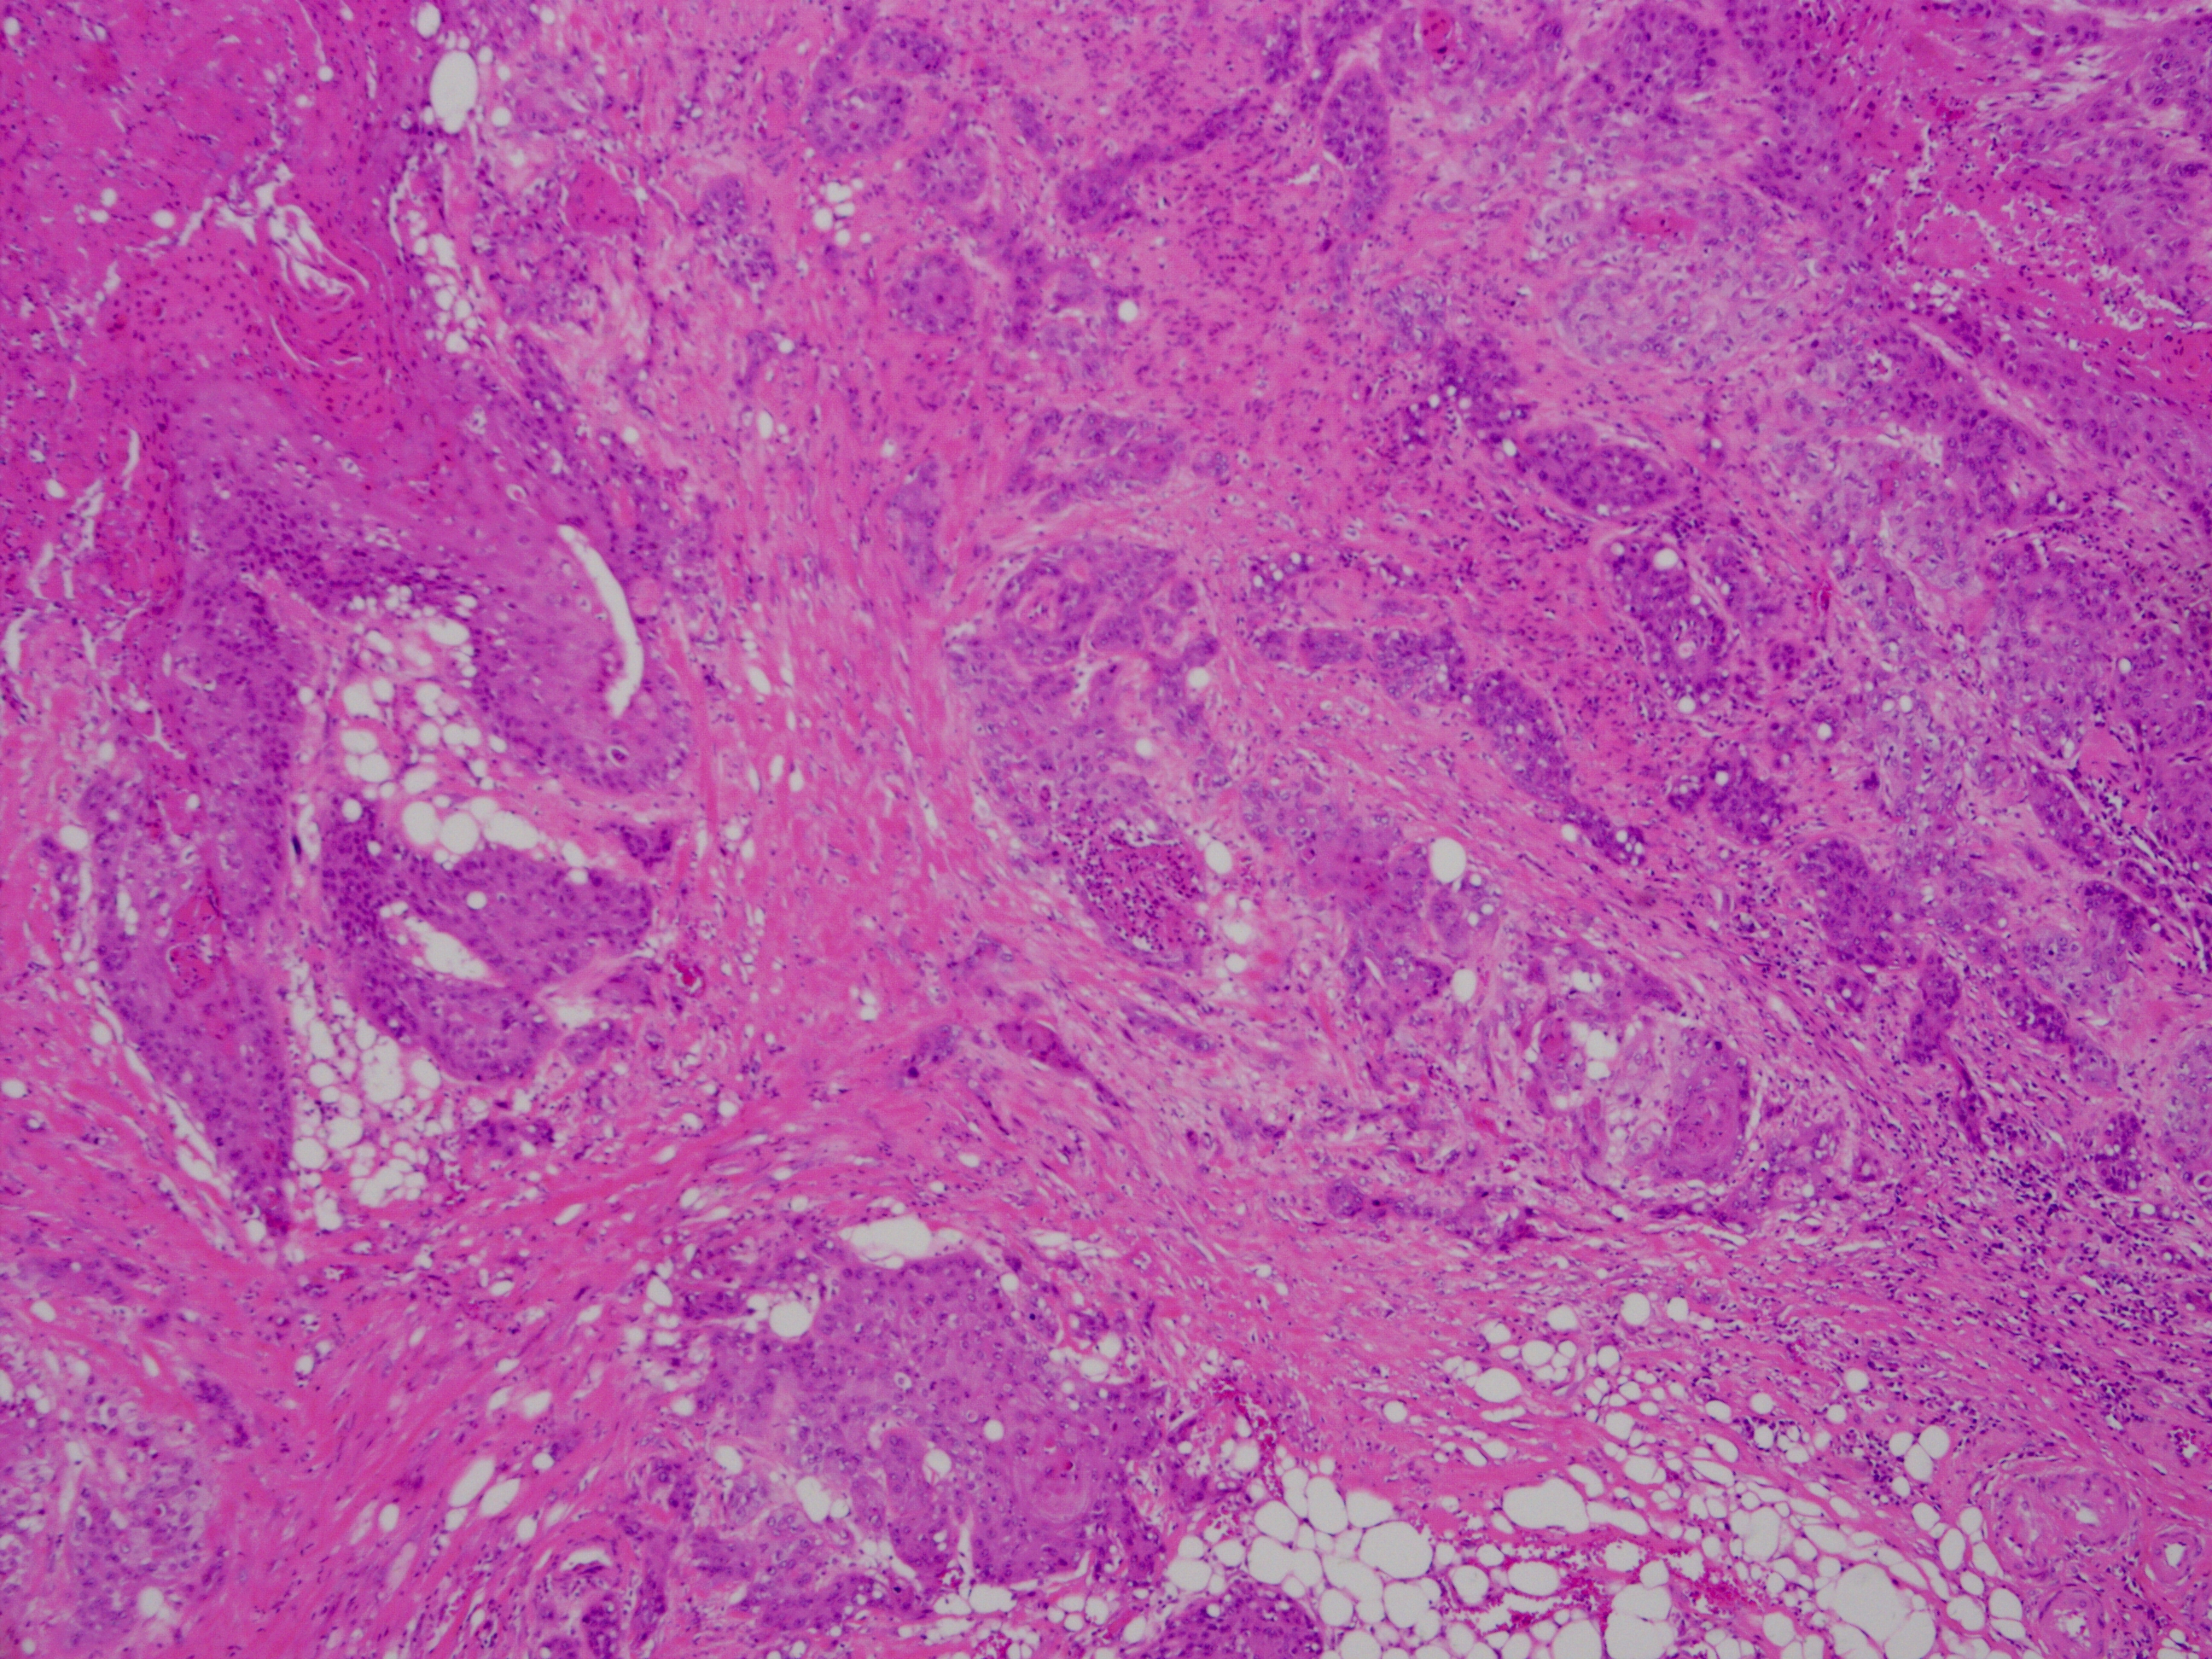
(H&E, ×40)
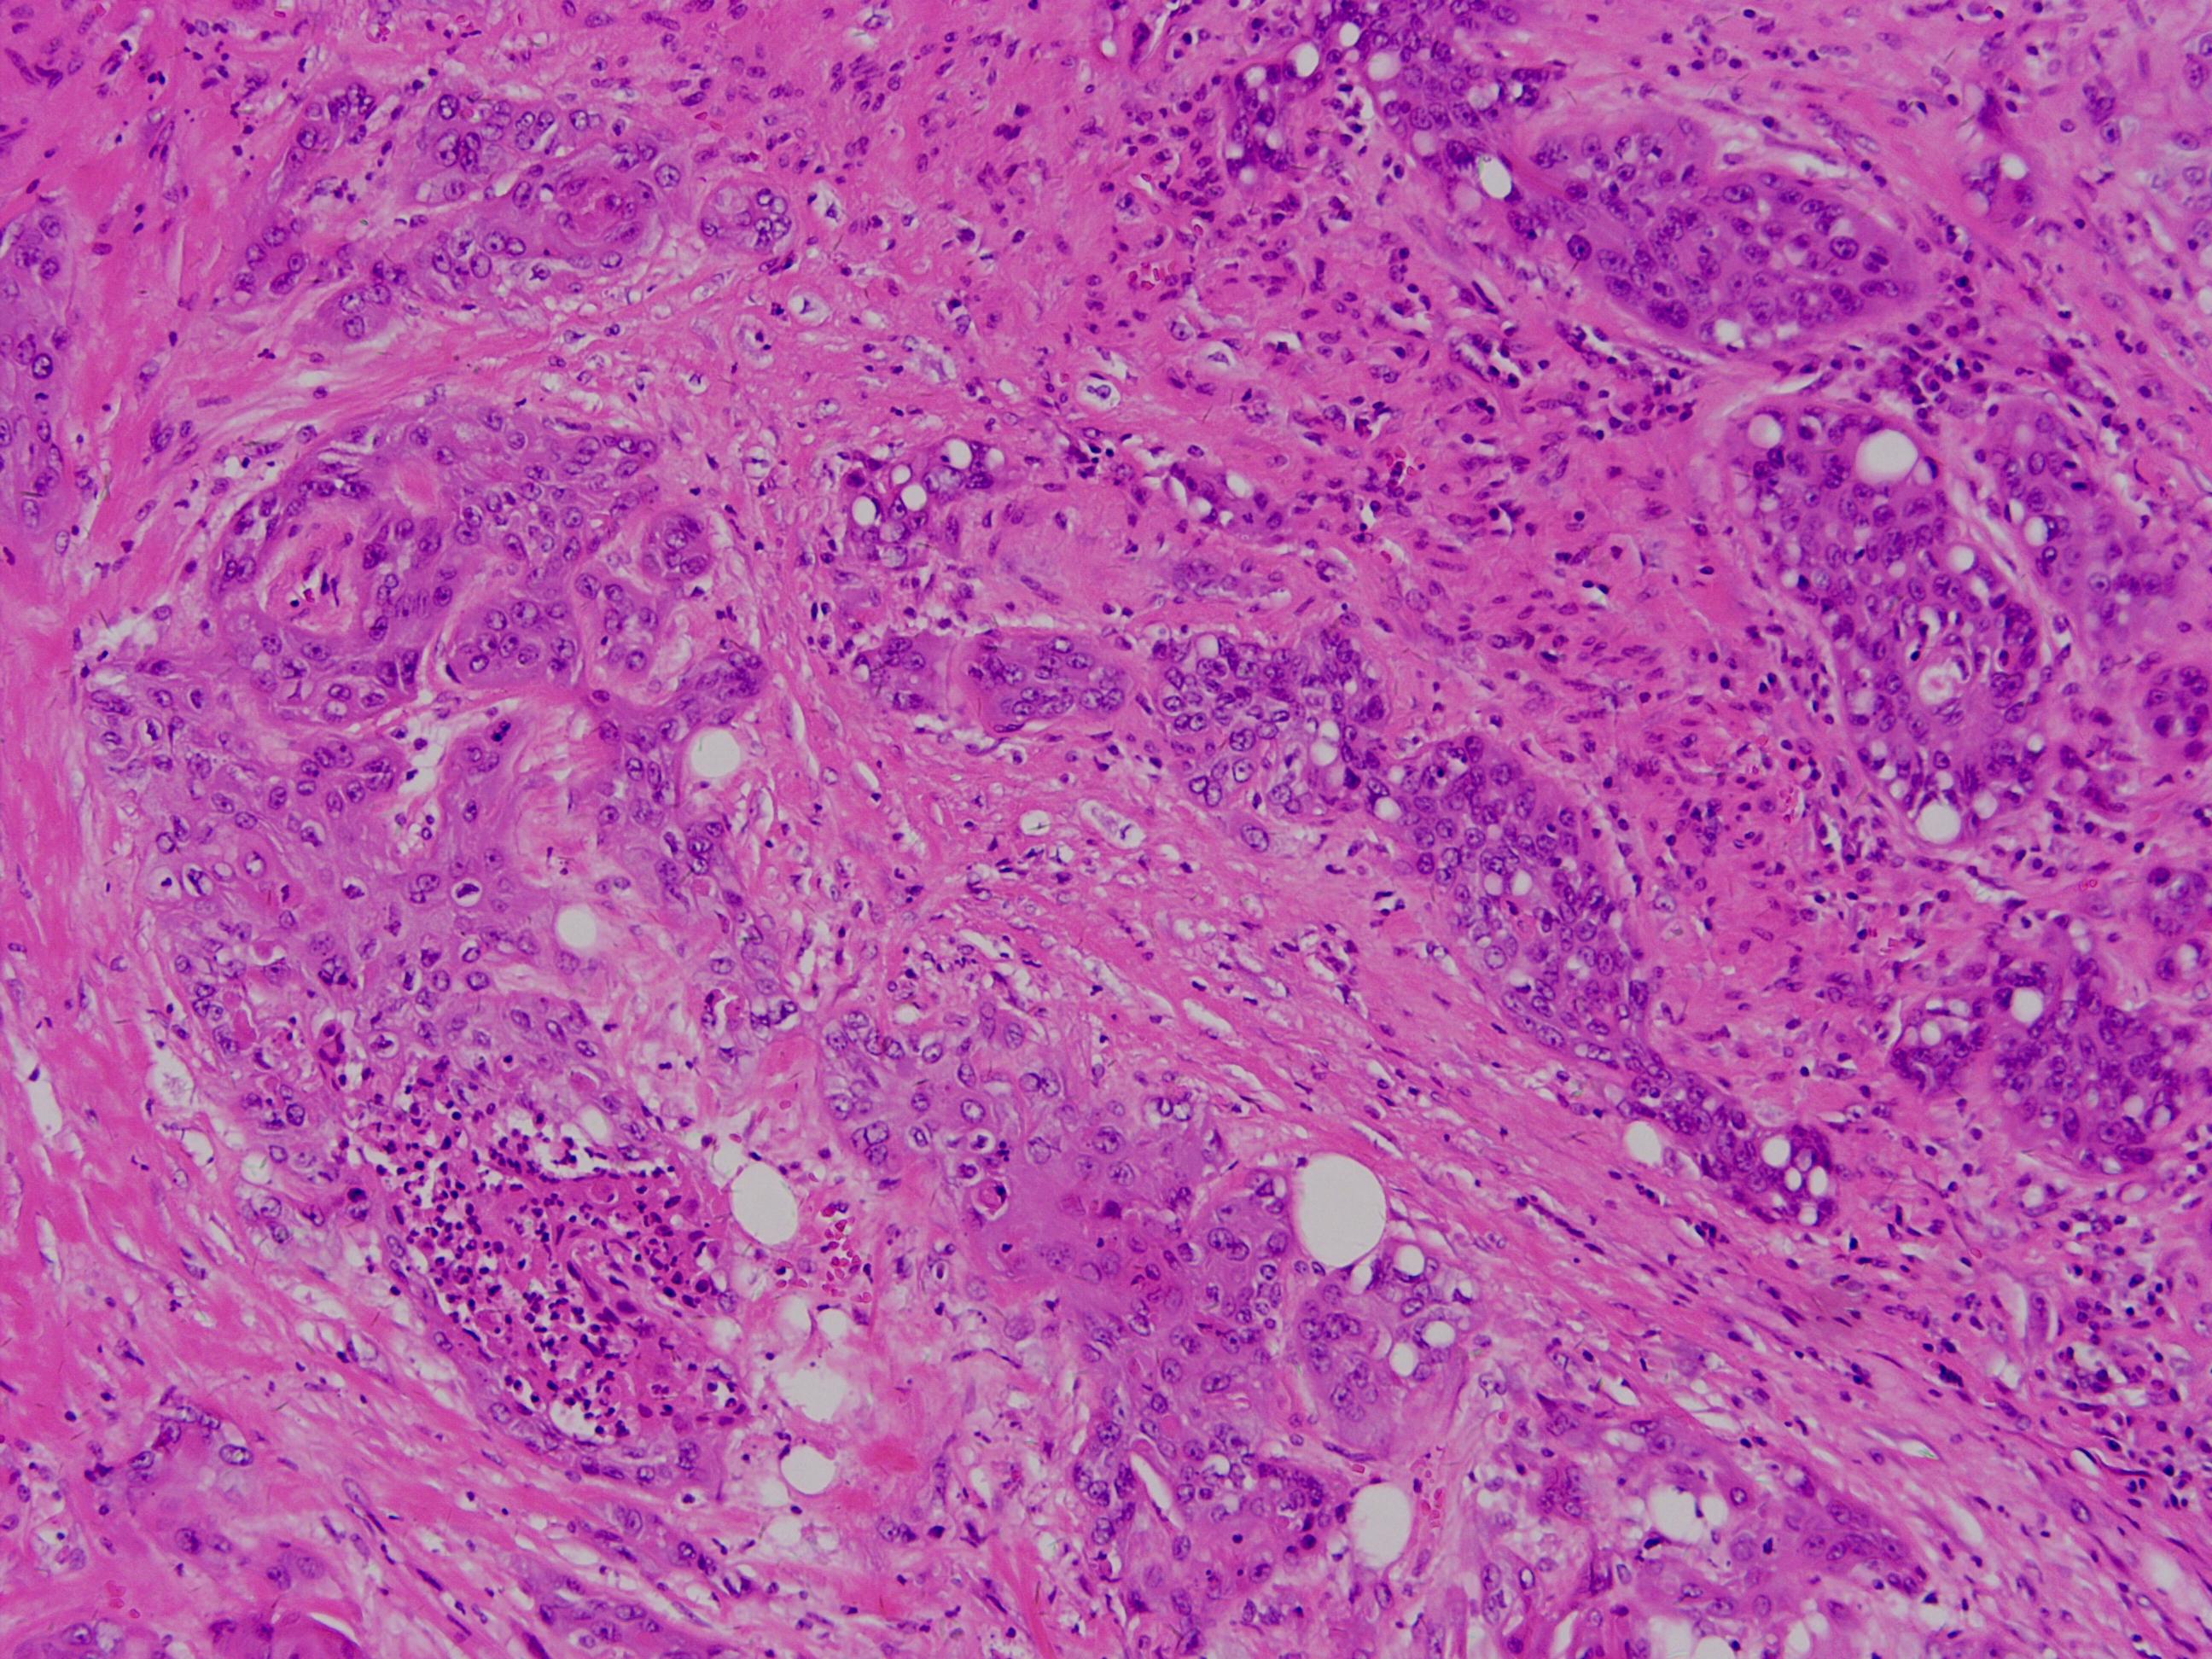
(H&E, ×100)
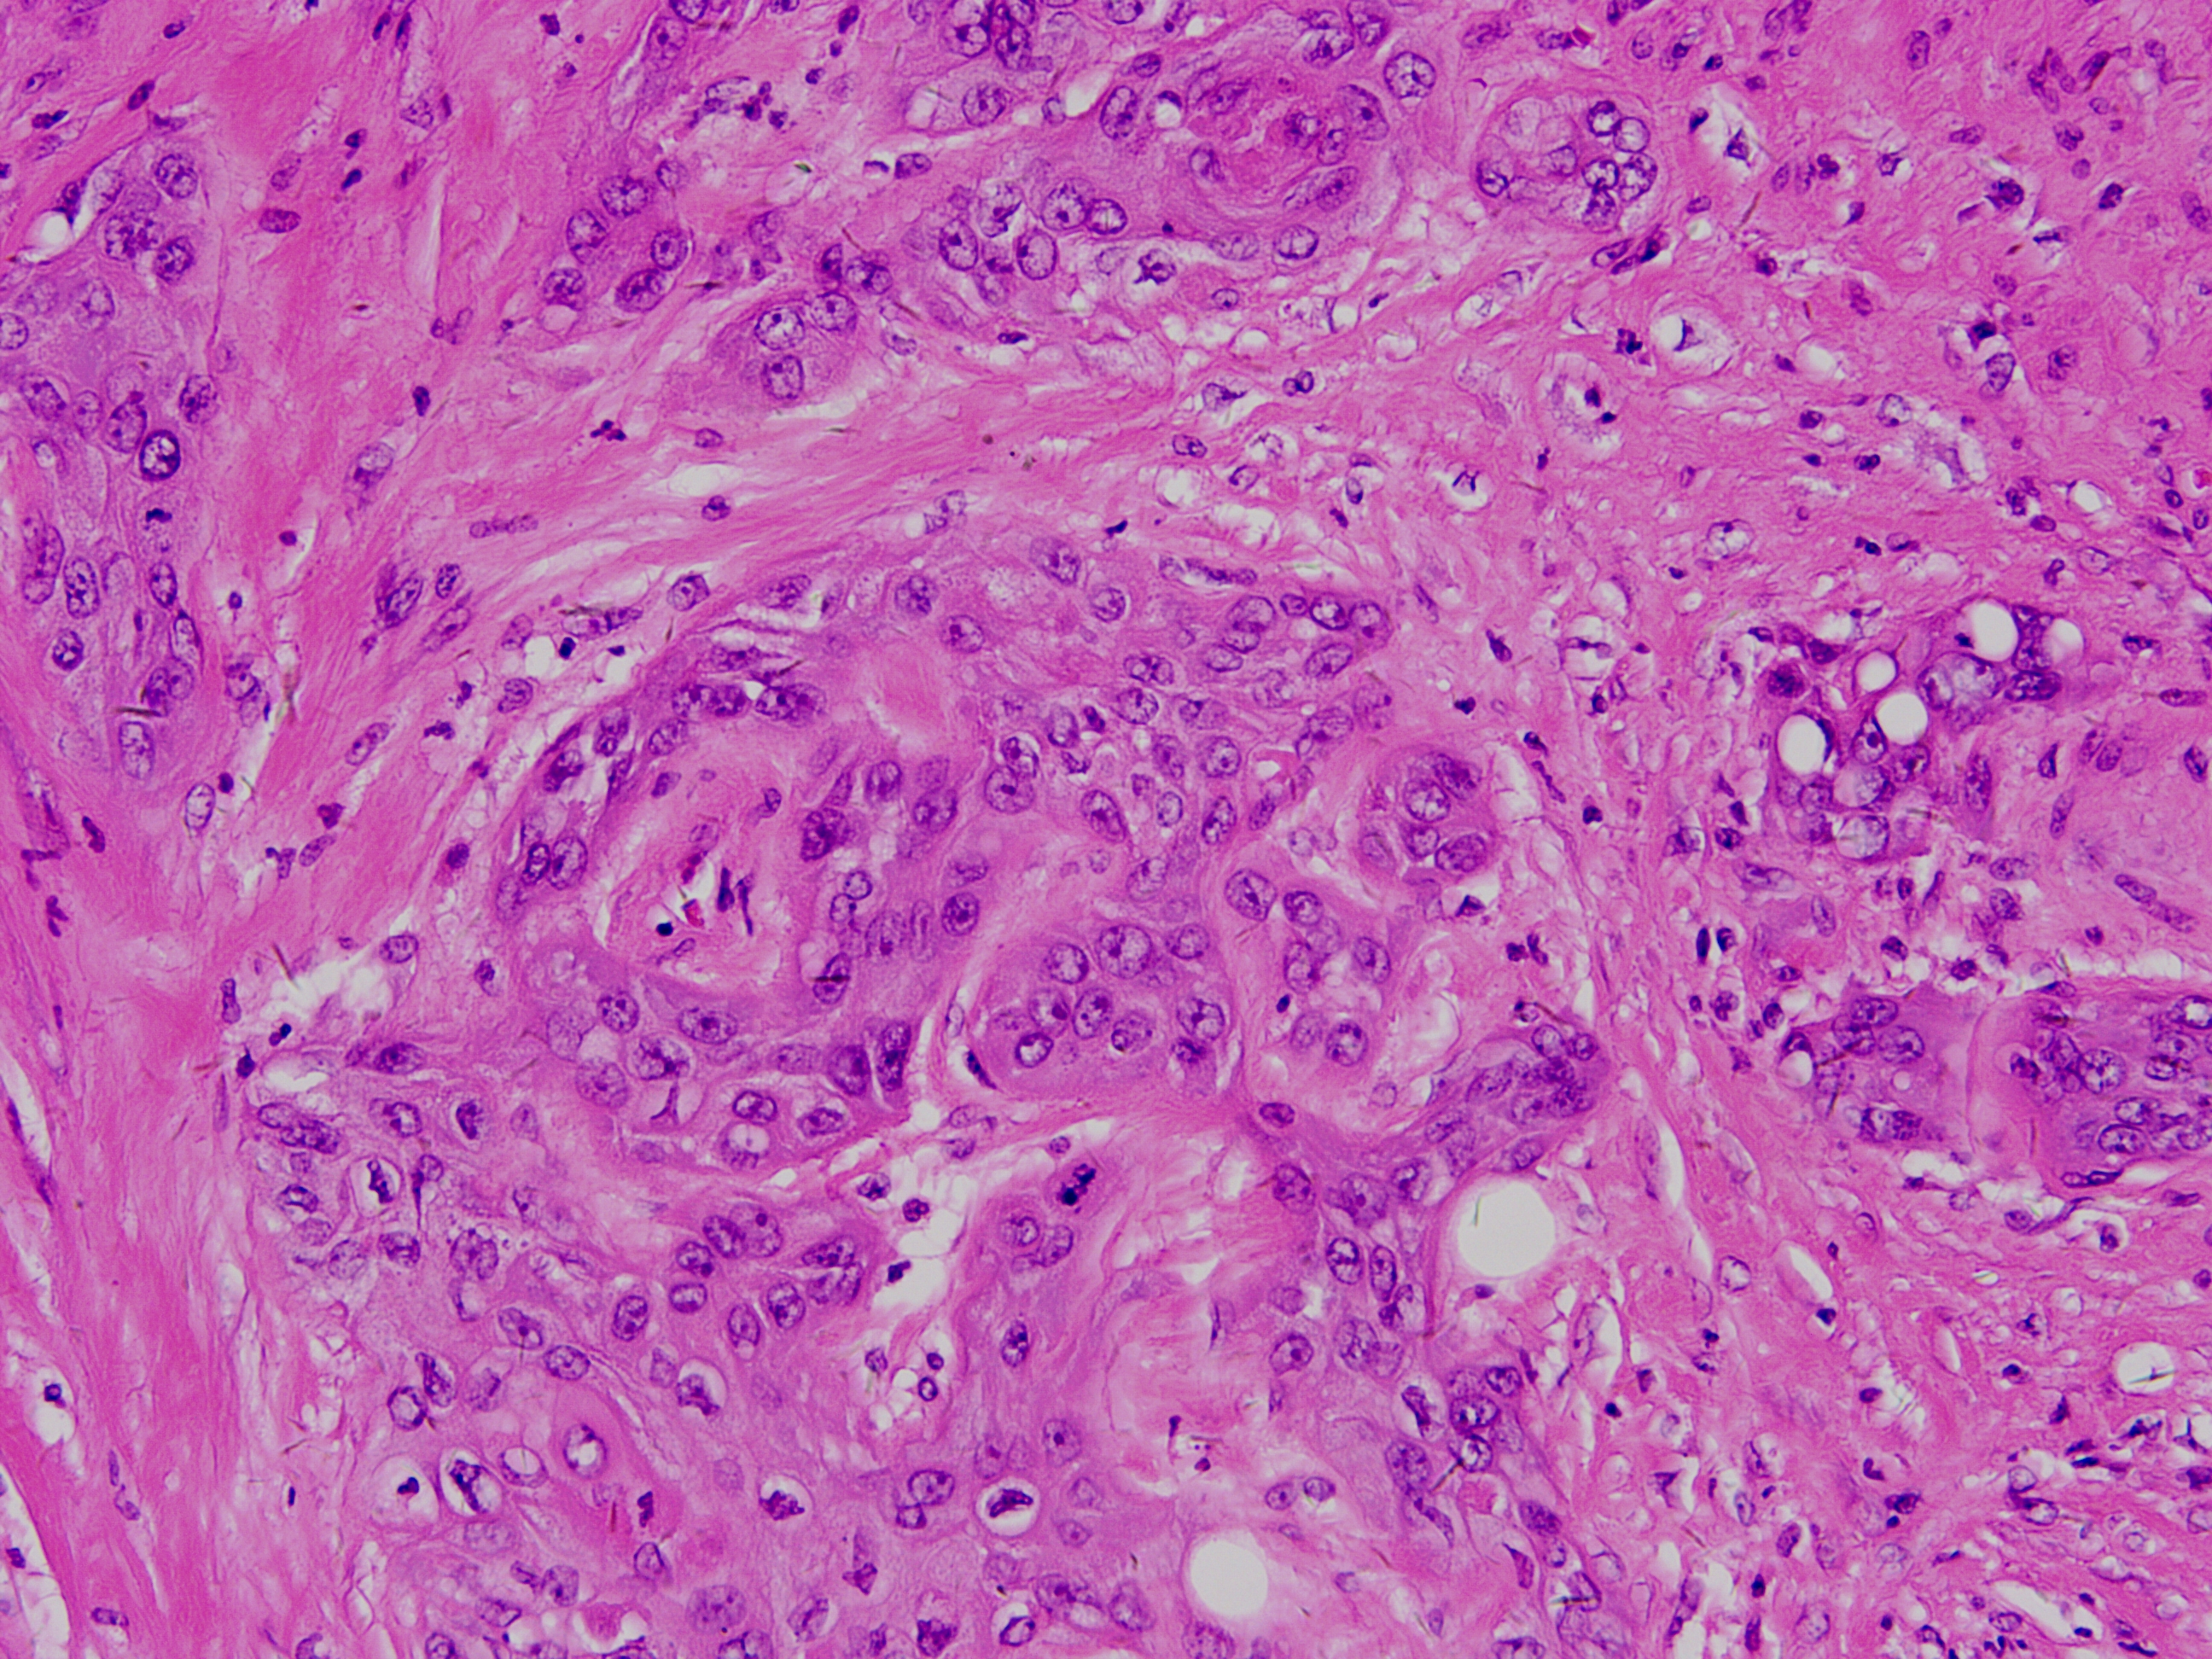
(H&E, ×200)
H&E-stained tissue from a patient who had surgery for a lesion of the gingiva or jaw. The photos show the lesion.
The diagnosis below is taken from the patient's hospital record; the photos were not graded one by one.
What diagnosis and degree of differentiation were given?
Moderately differentiated squamous cell carcinoma (G2).